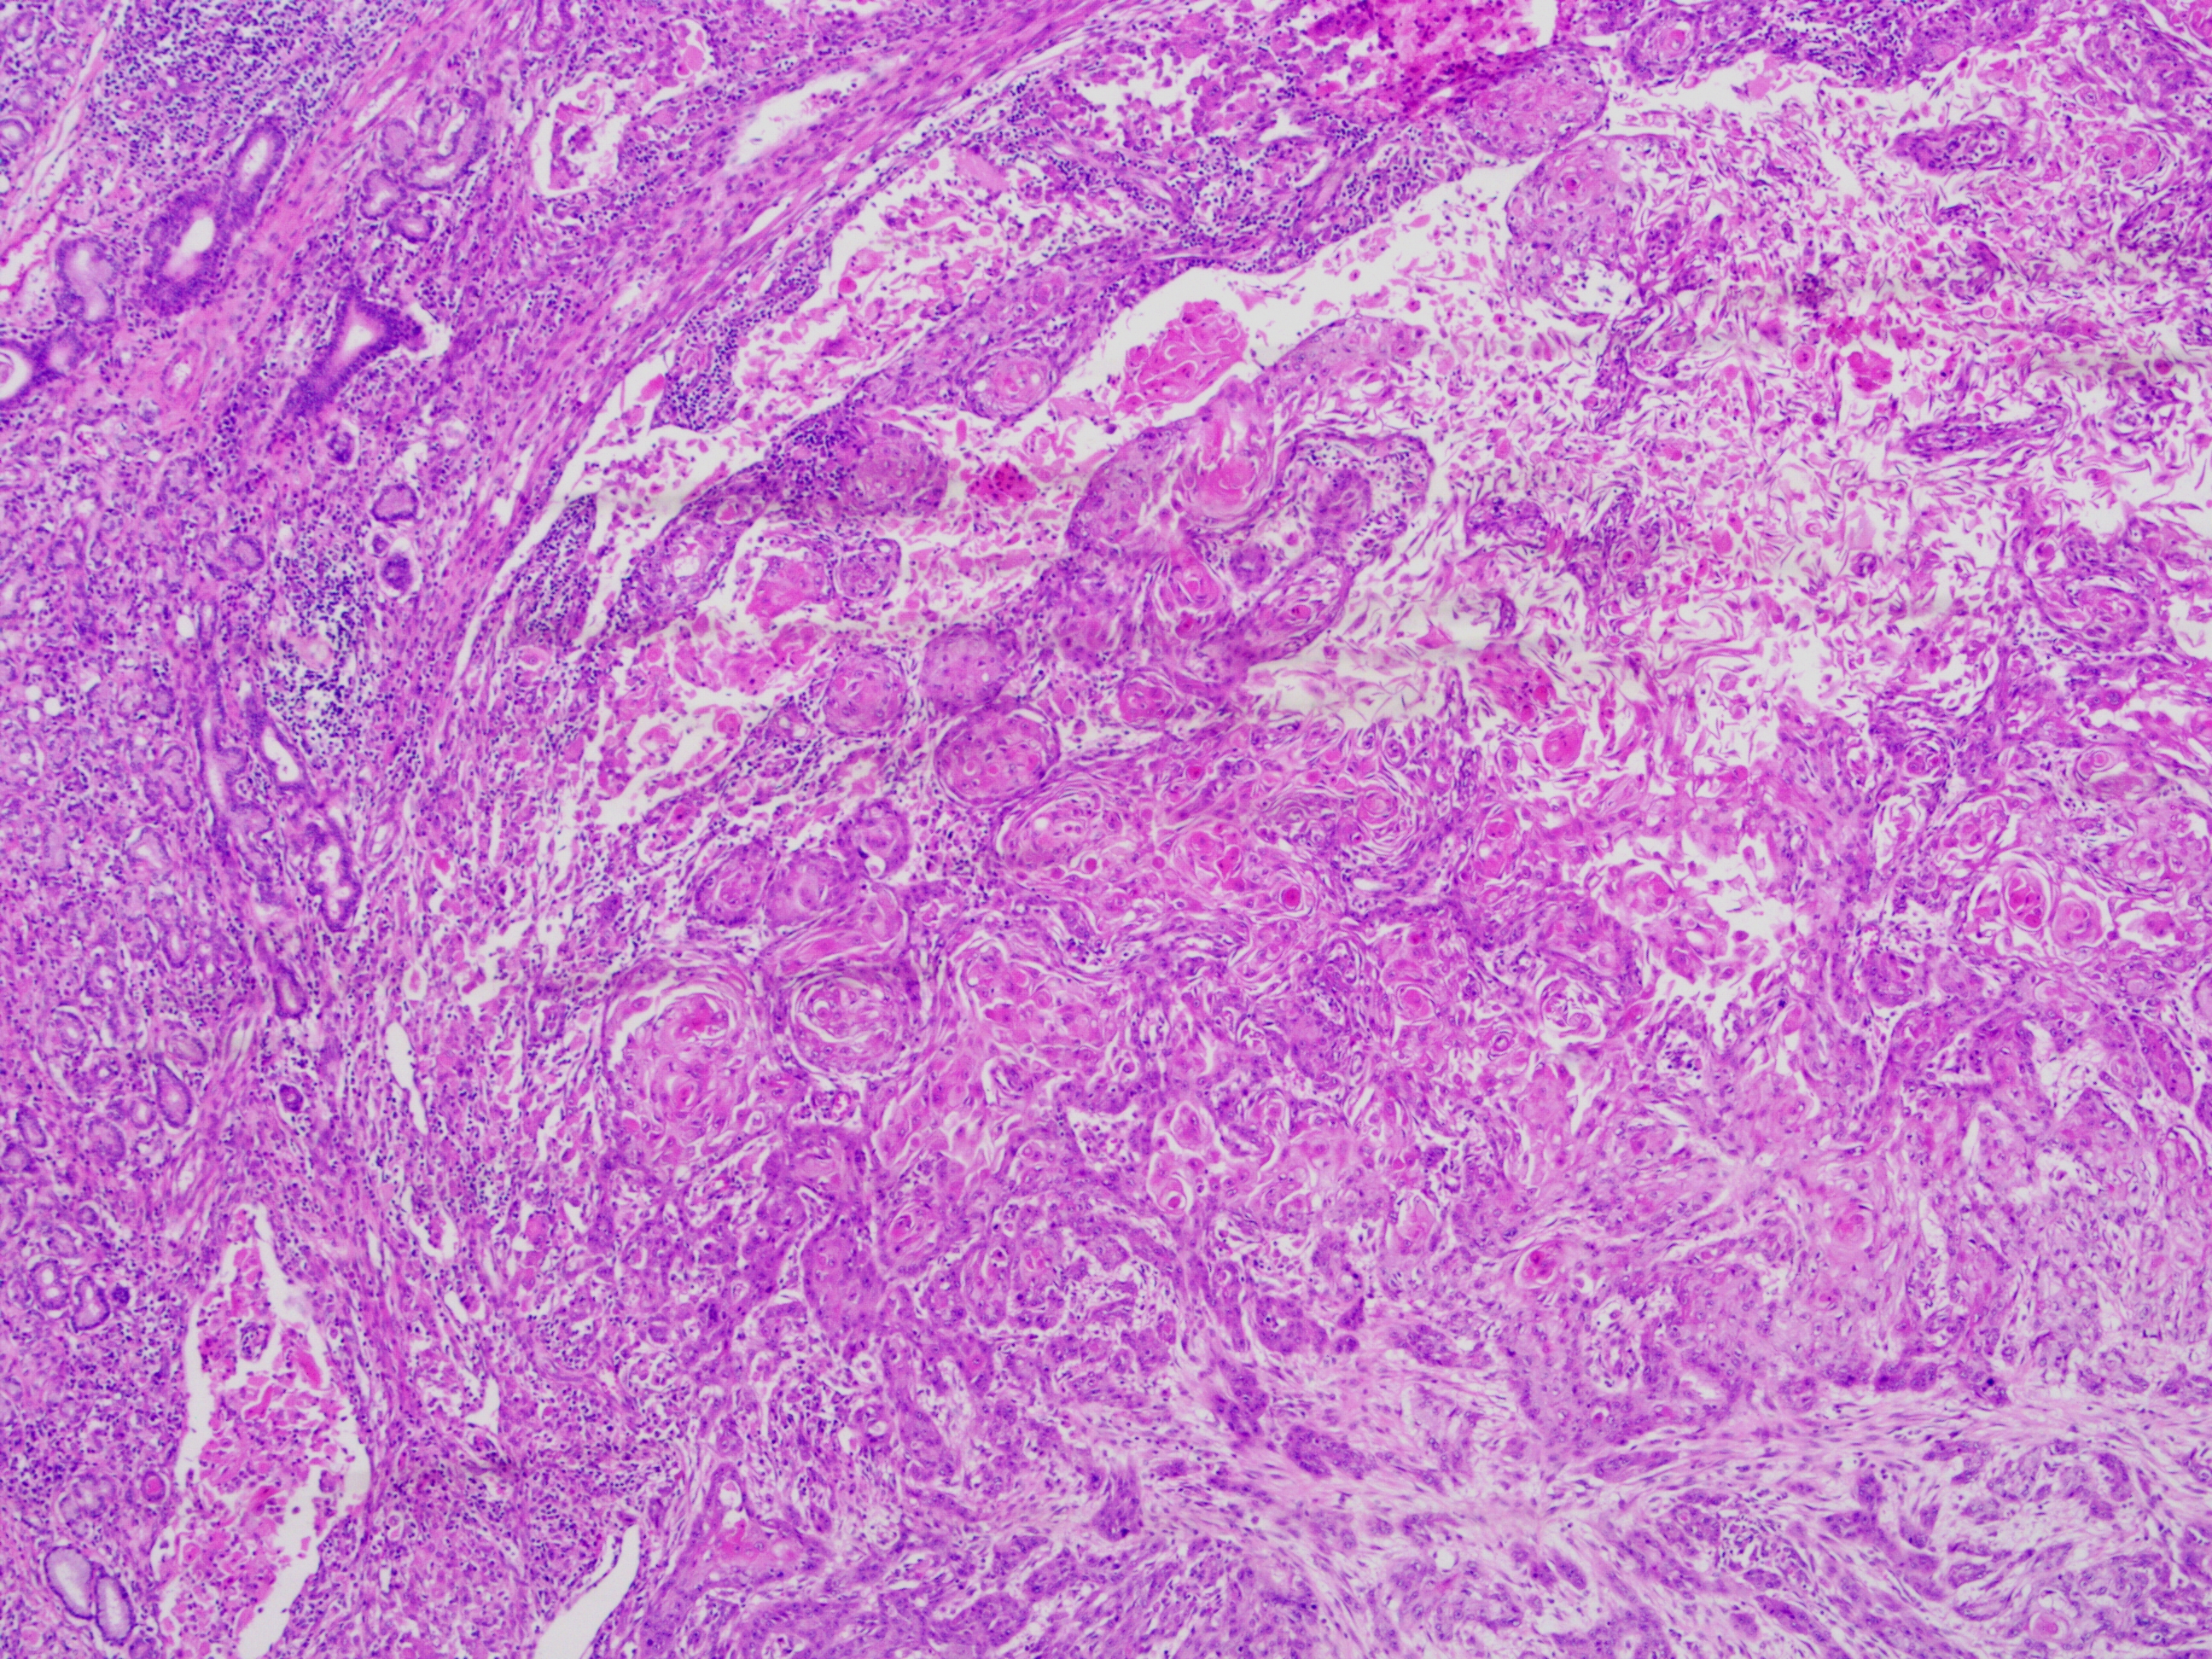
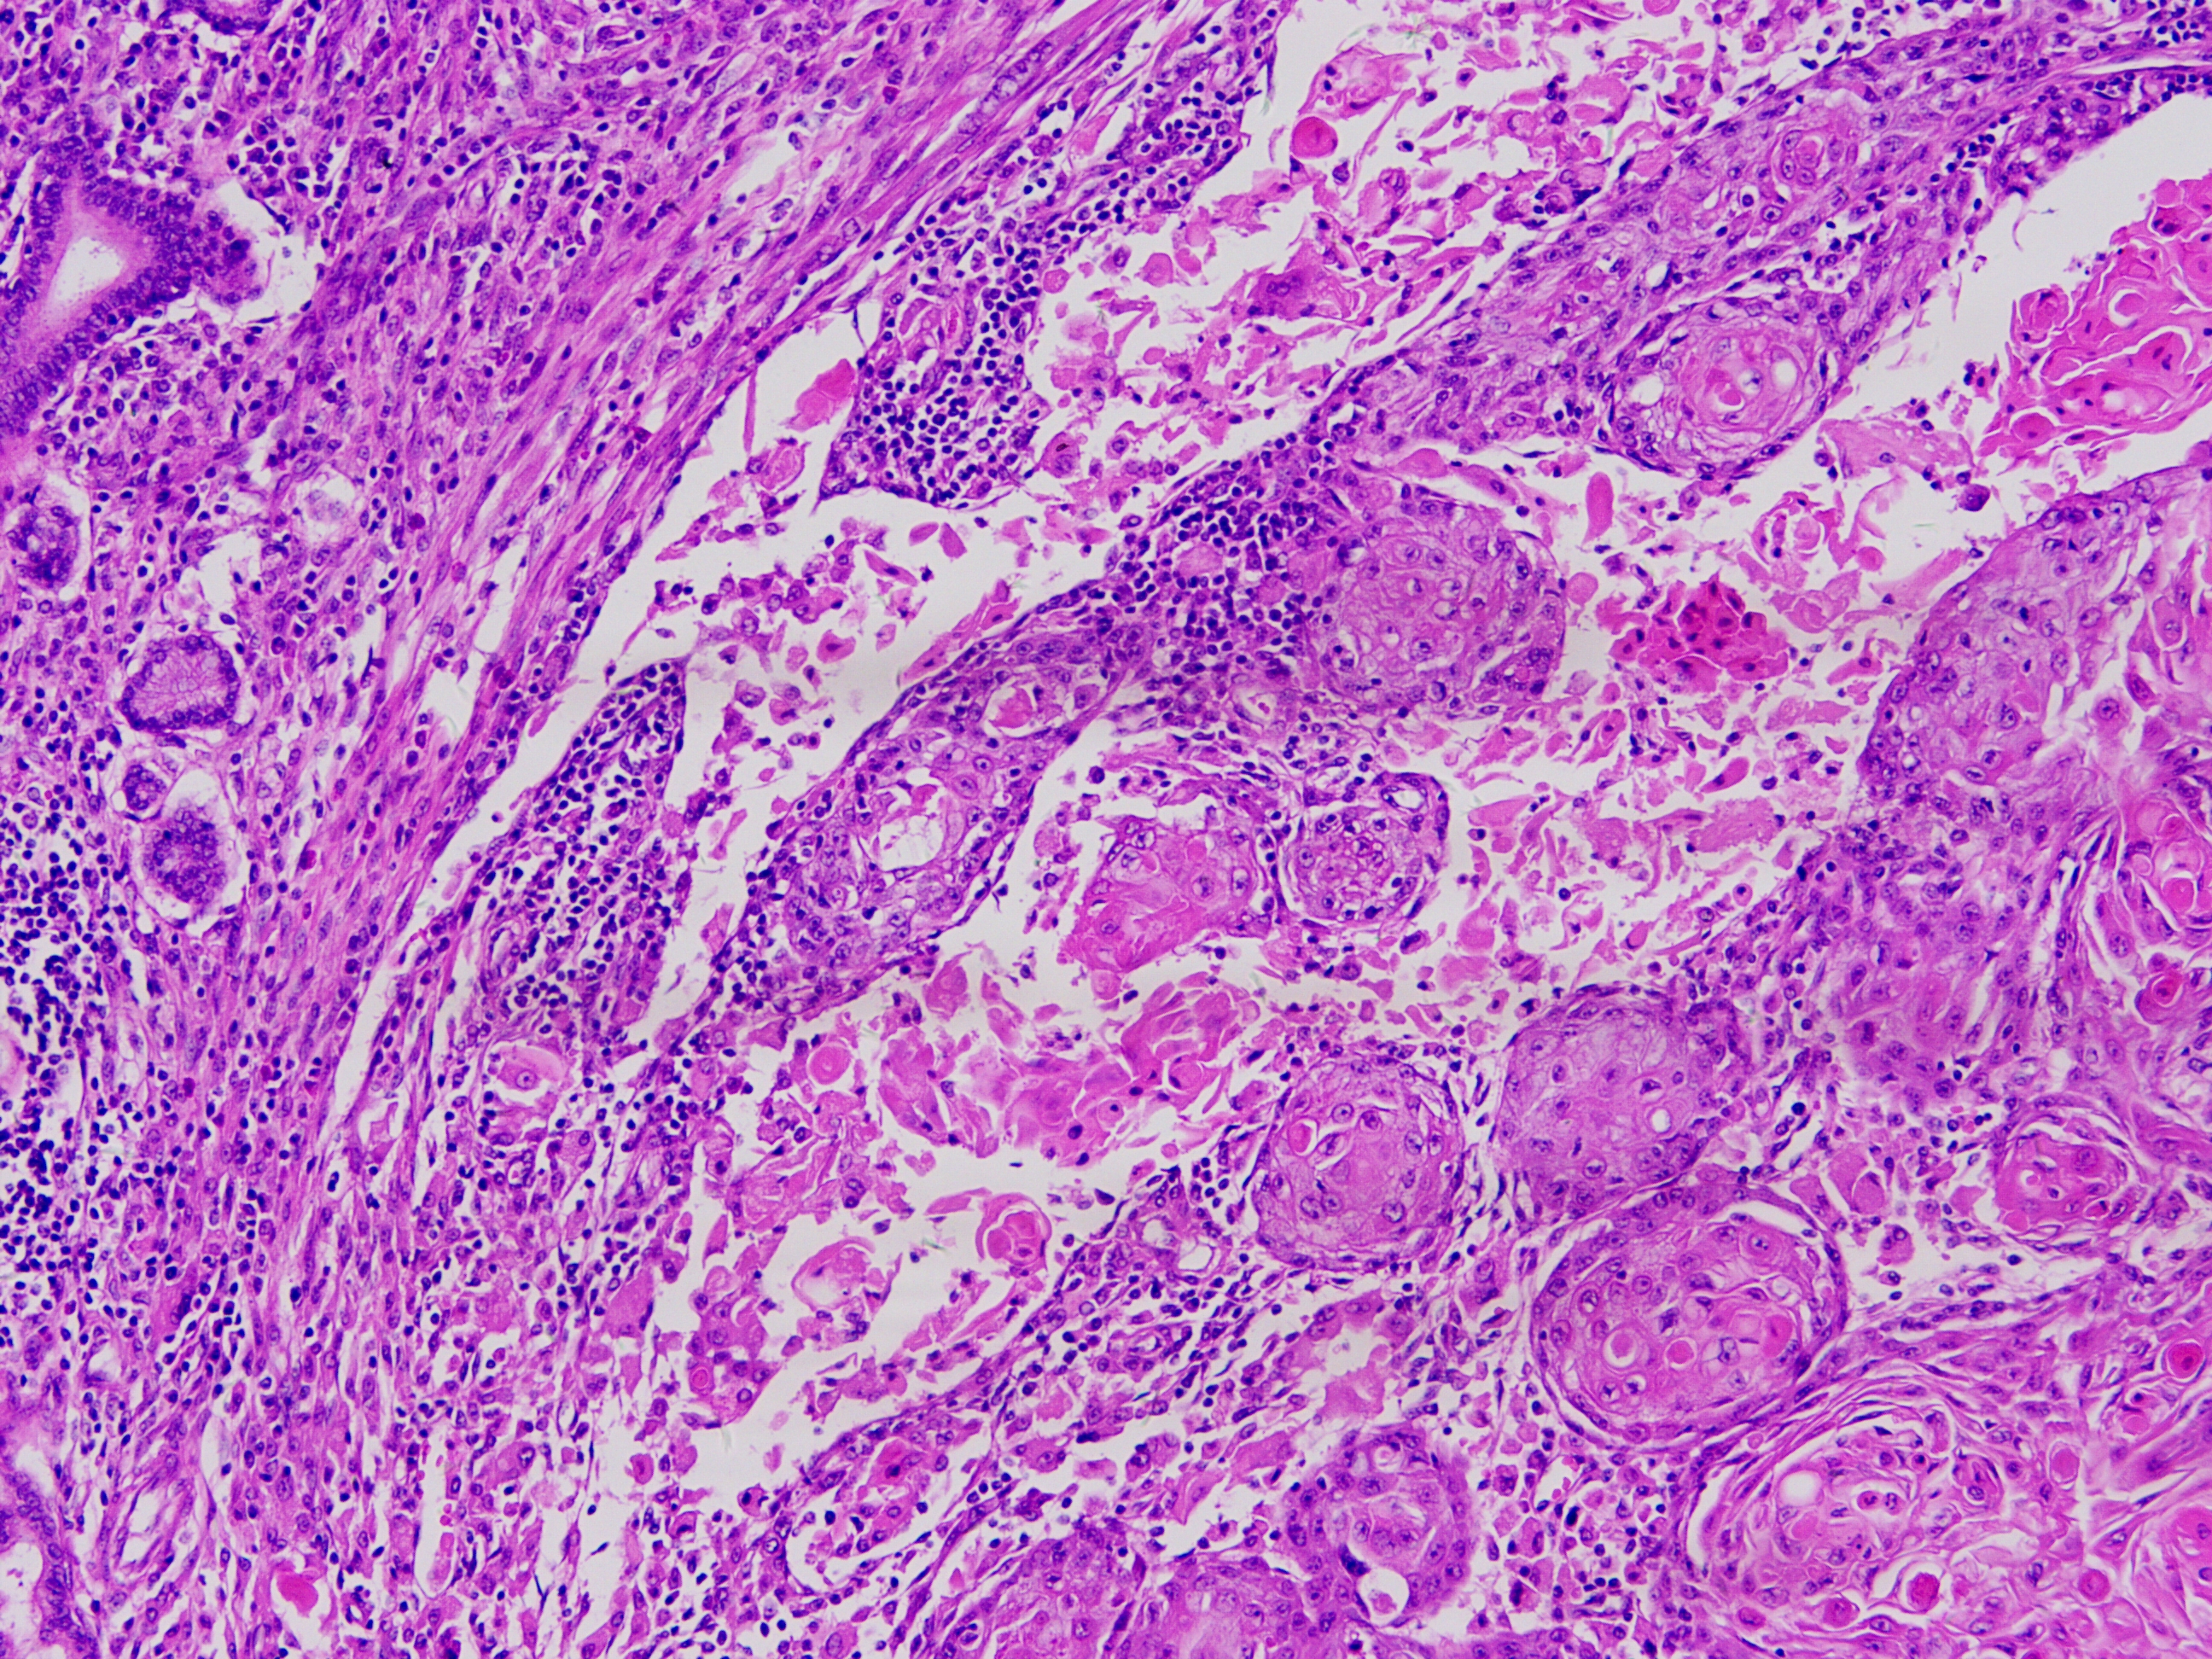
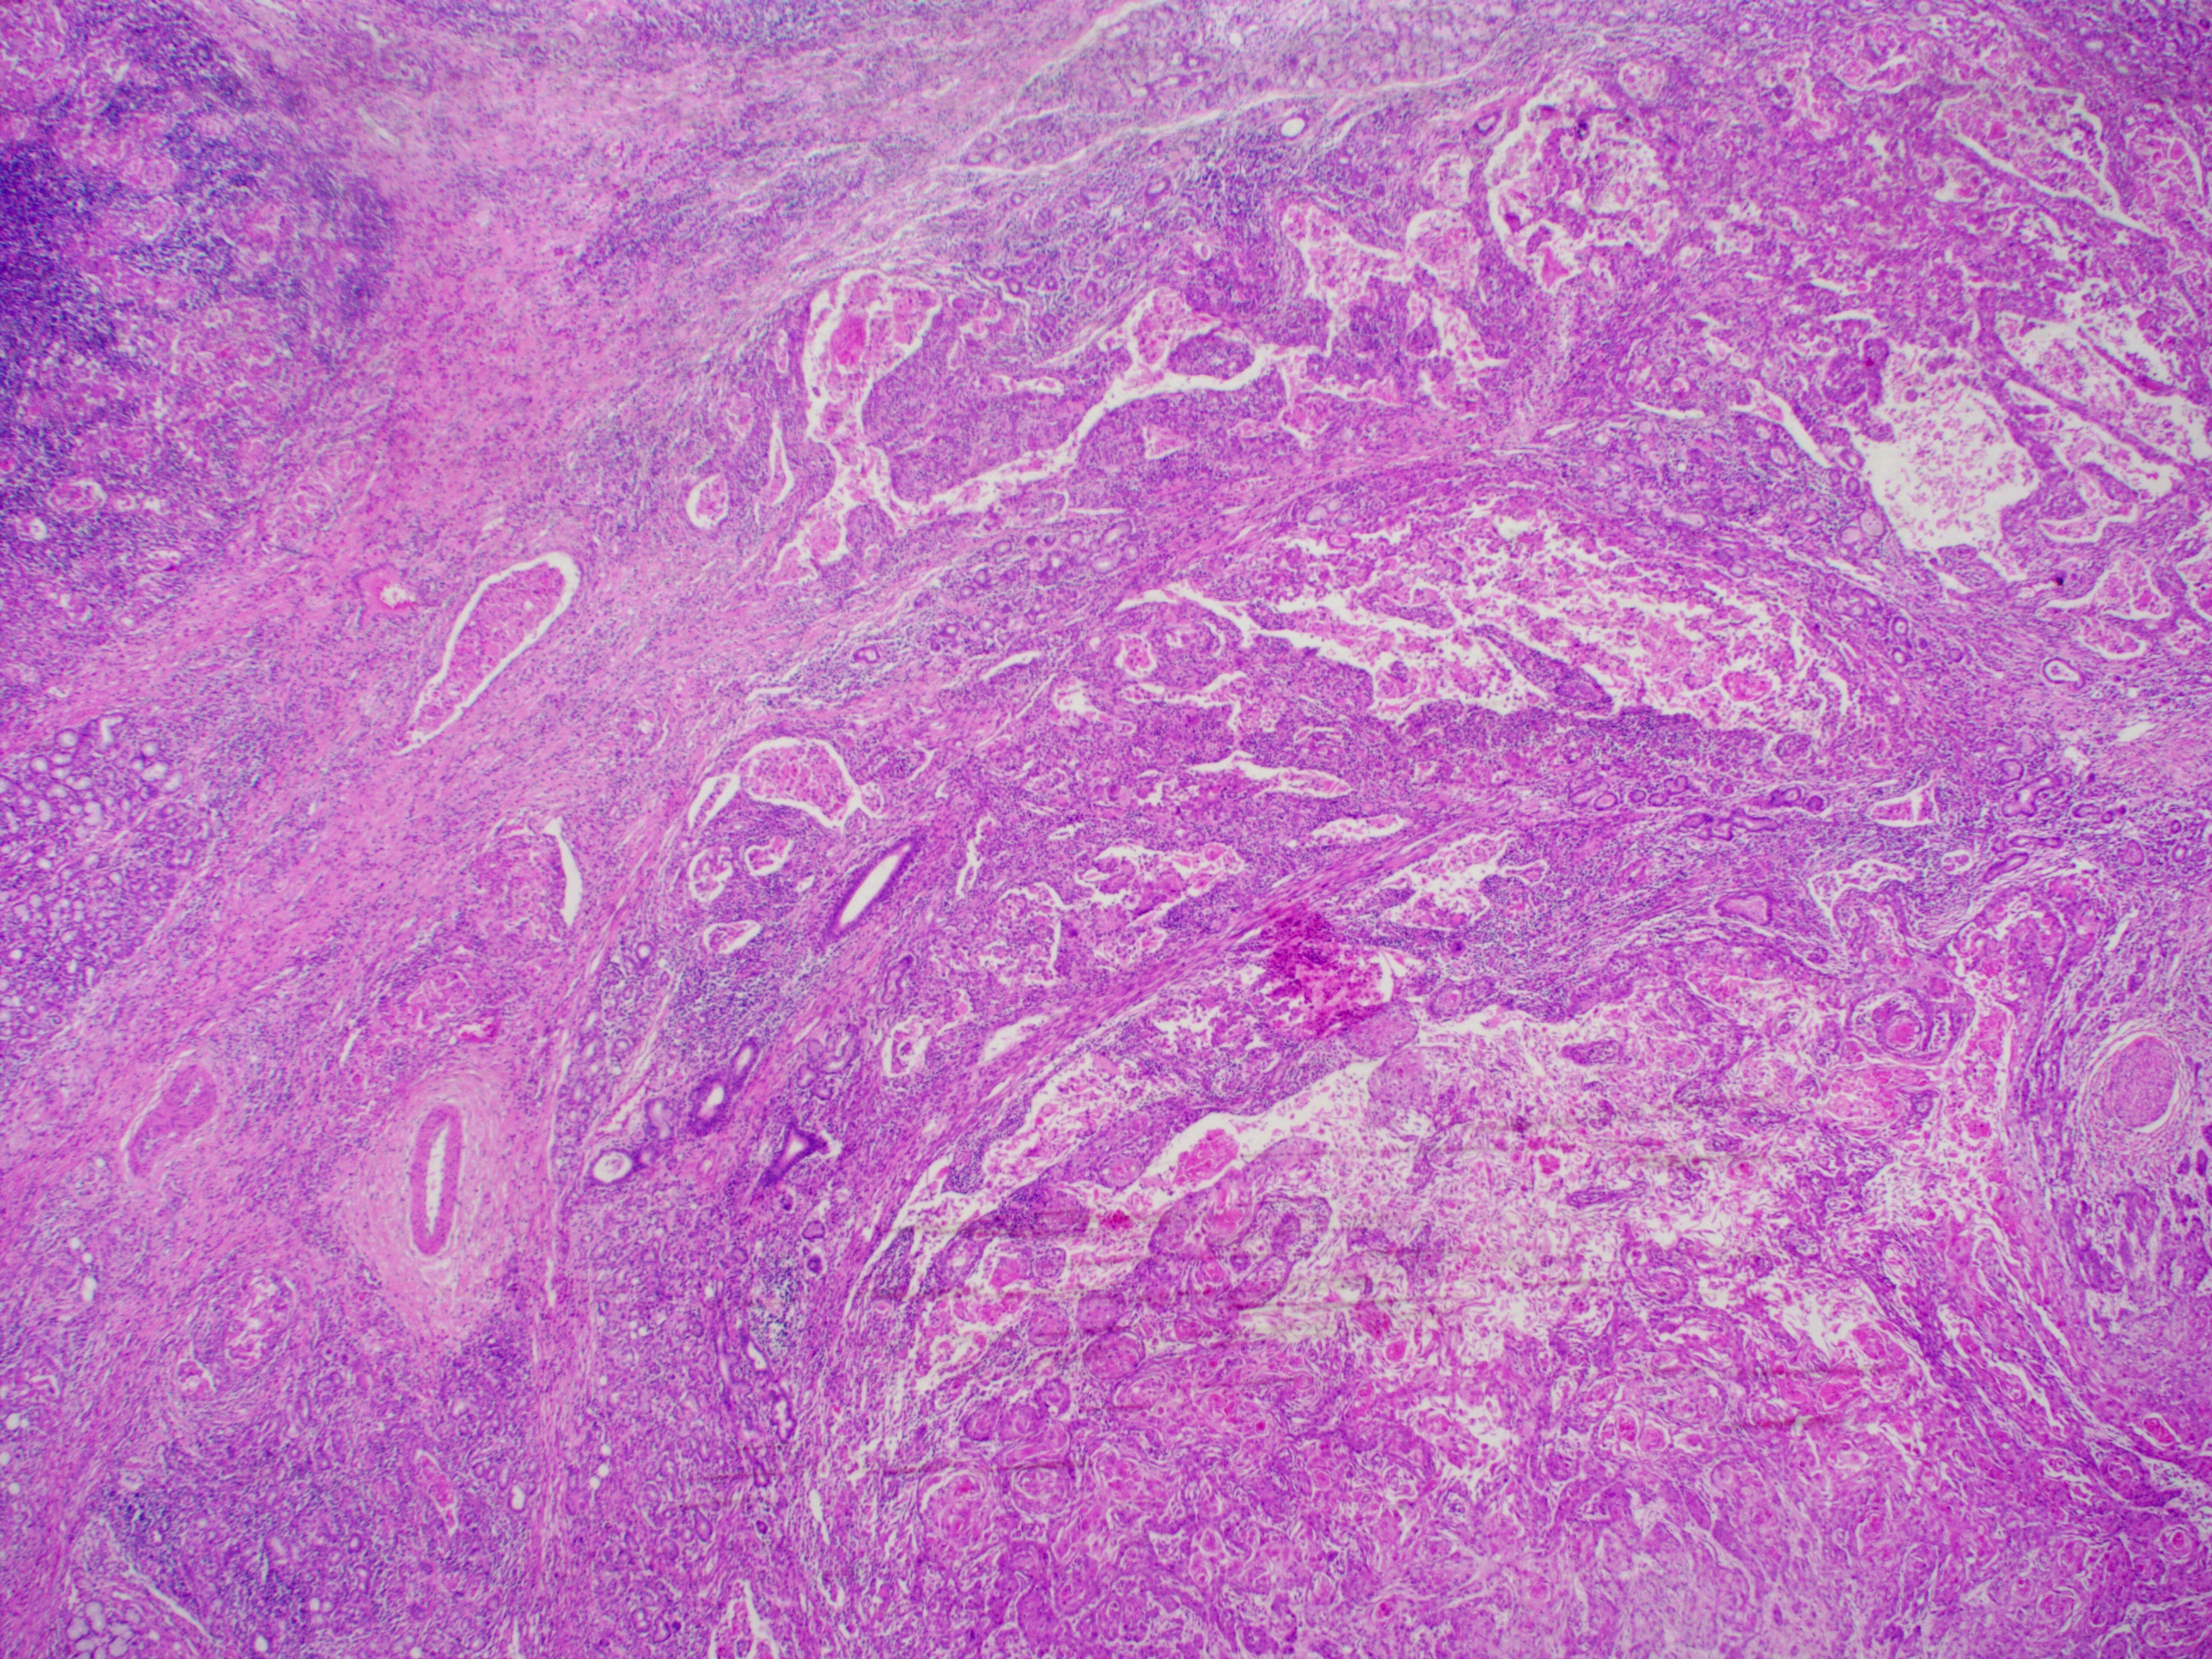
H&E section from the tongue showing the tumor core at total magnifications of 40×, 100× and 20×, in that order.
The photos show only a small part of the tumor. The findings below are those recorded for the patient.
Diagnosis: oral squamous cell carcinoma
Histologic grade: moderately differentiated
Vascular invasion: not recorded
Perineural invasion (PNI): not recorded
Metastasis to head and neck lymph nodes: not recorded
Surgical margin: negative